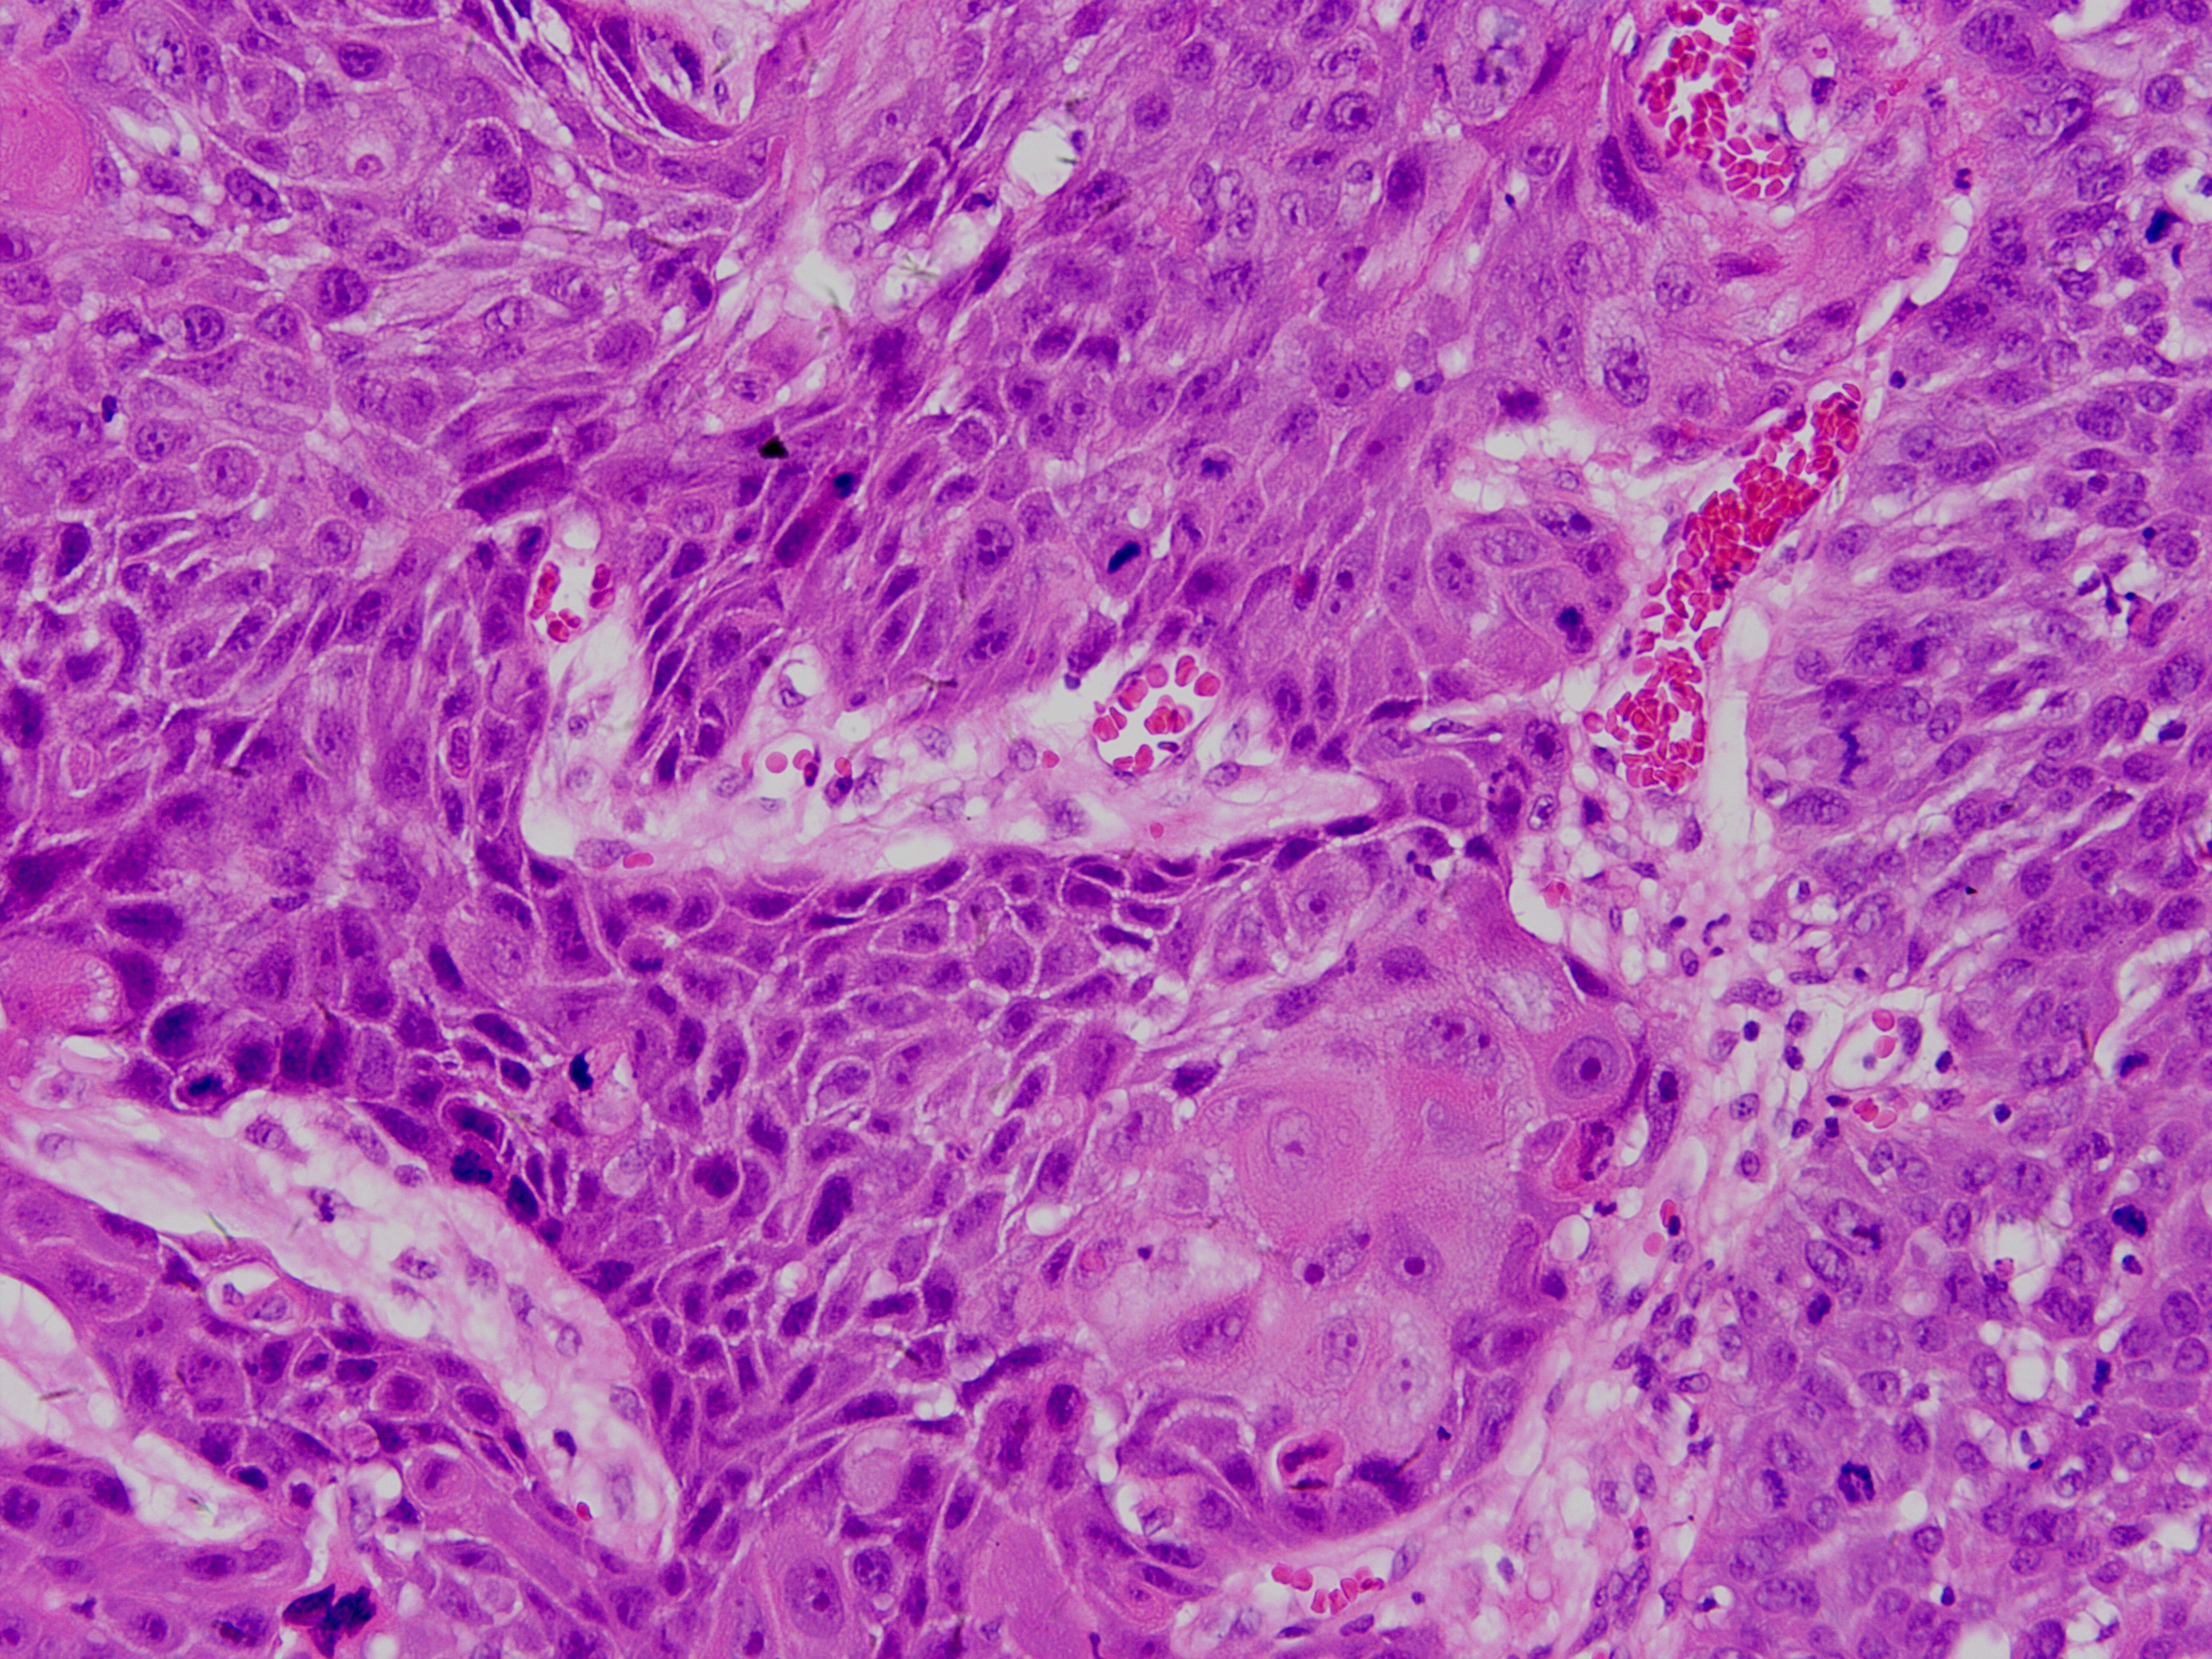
View 1: original magnification ×200.
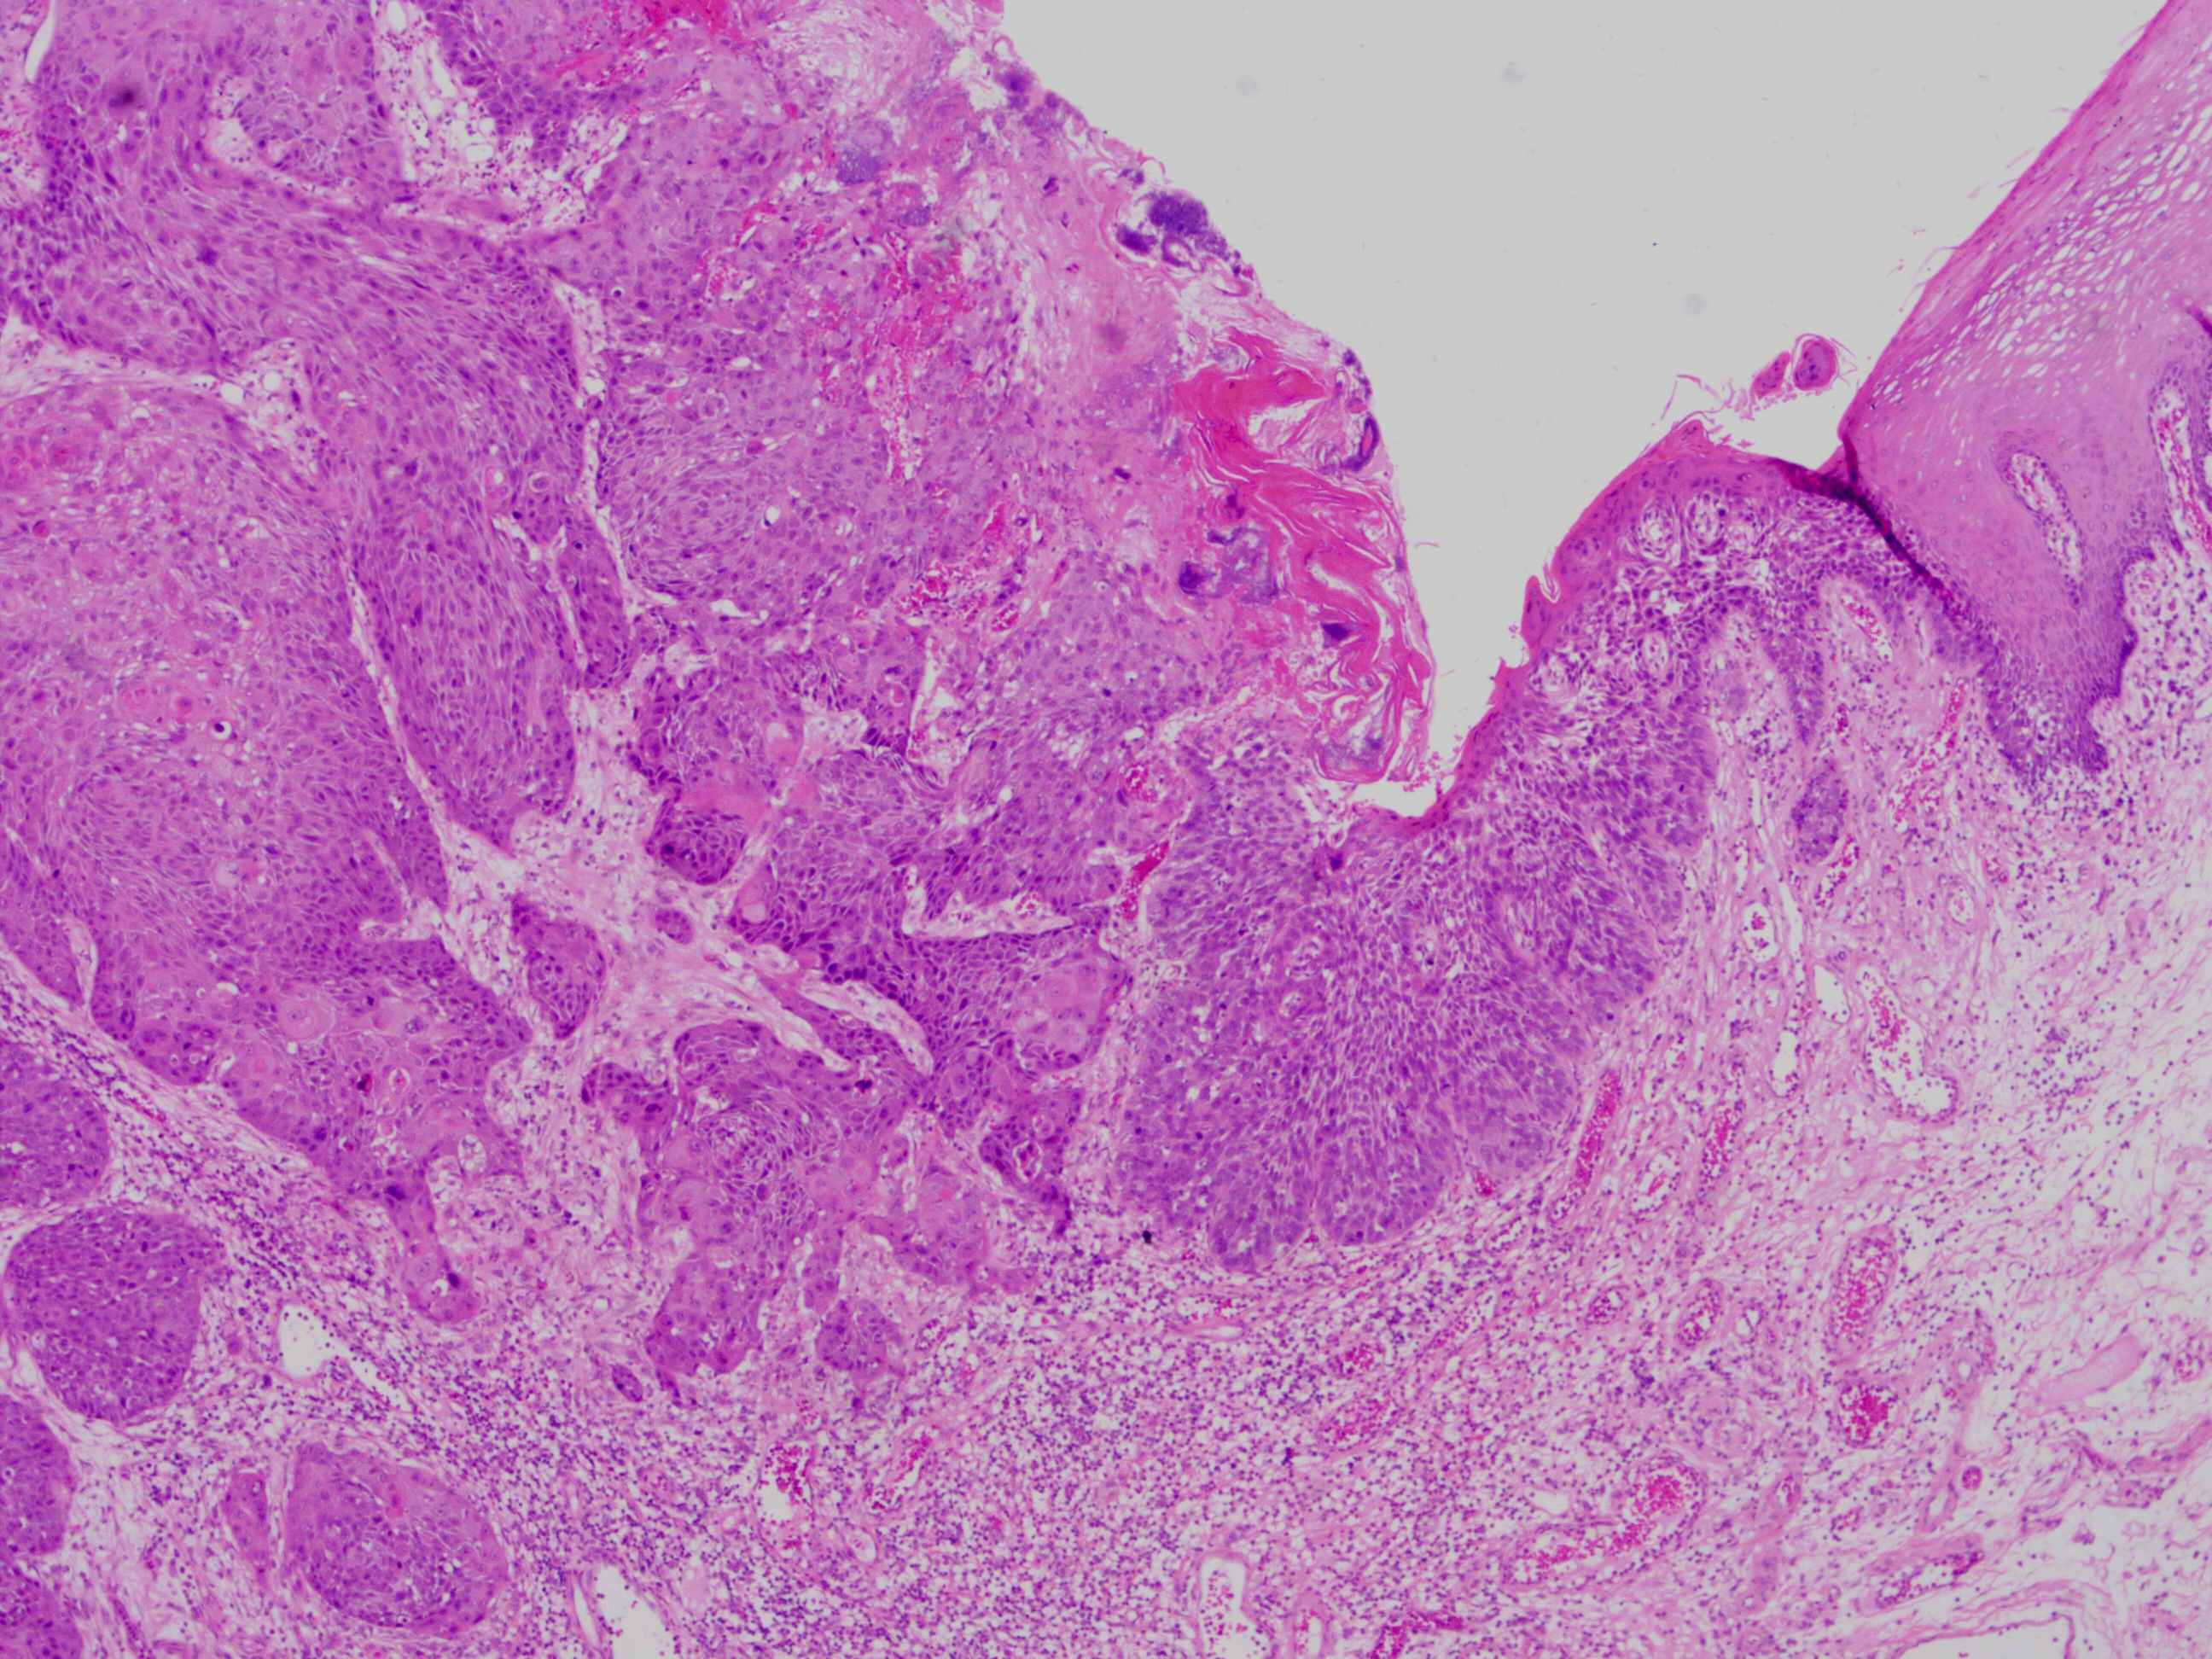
View 2: original magnification ×40.
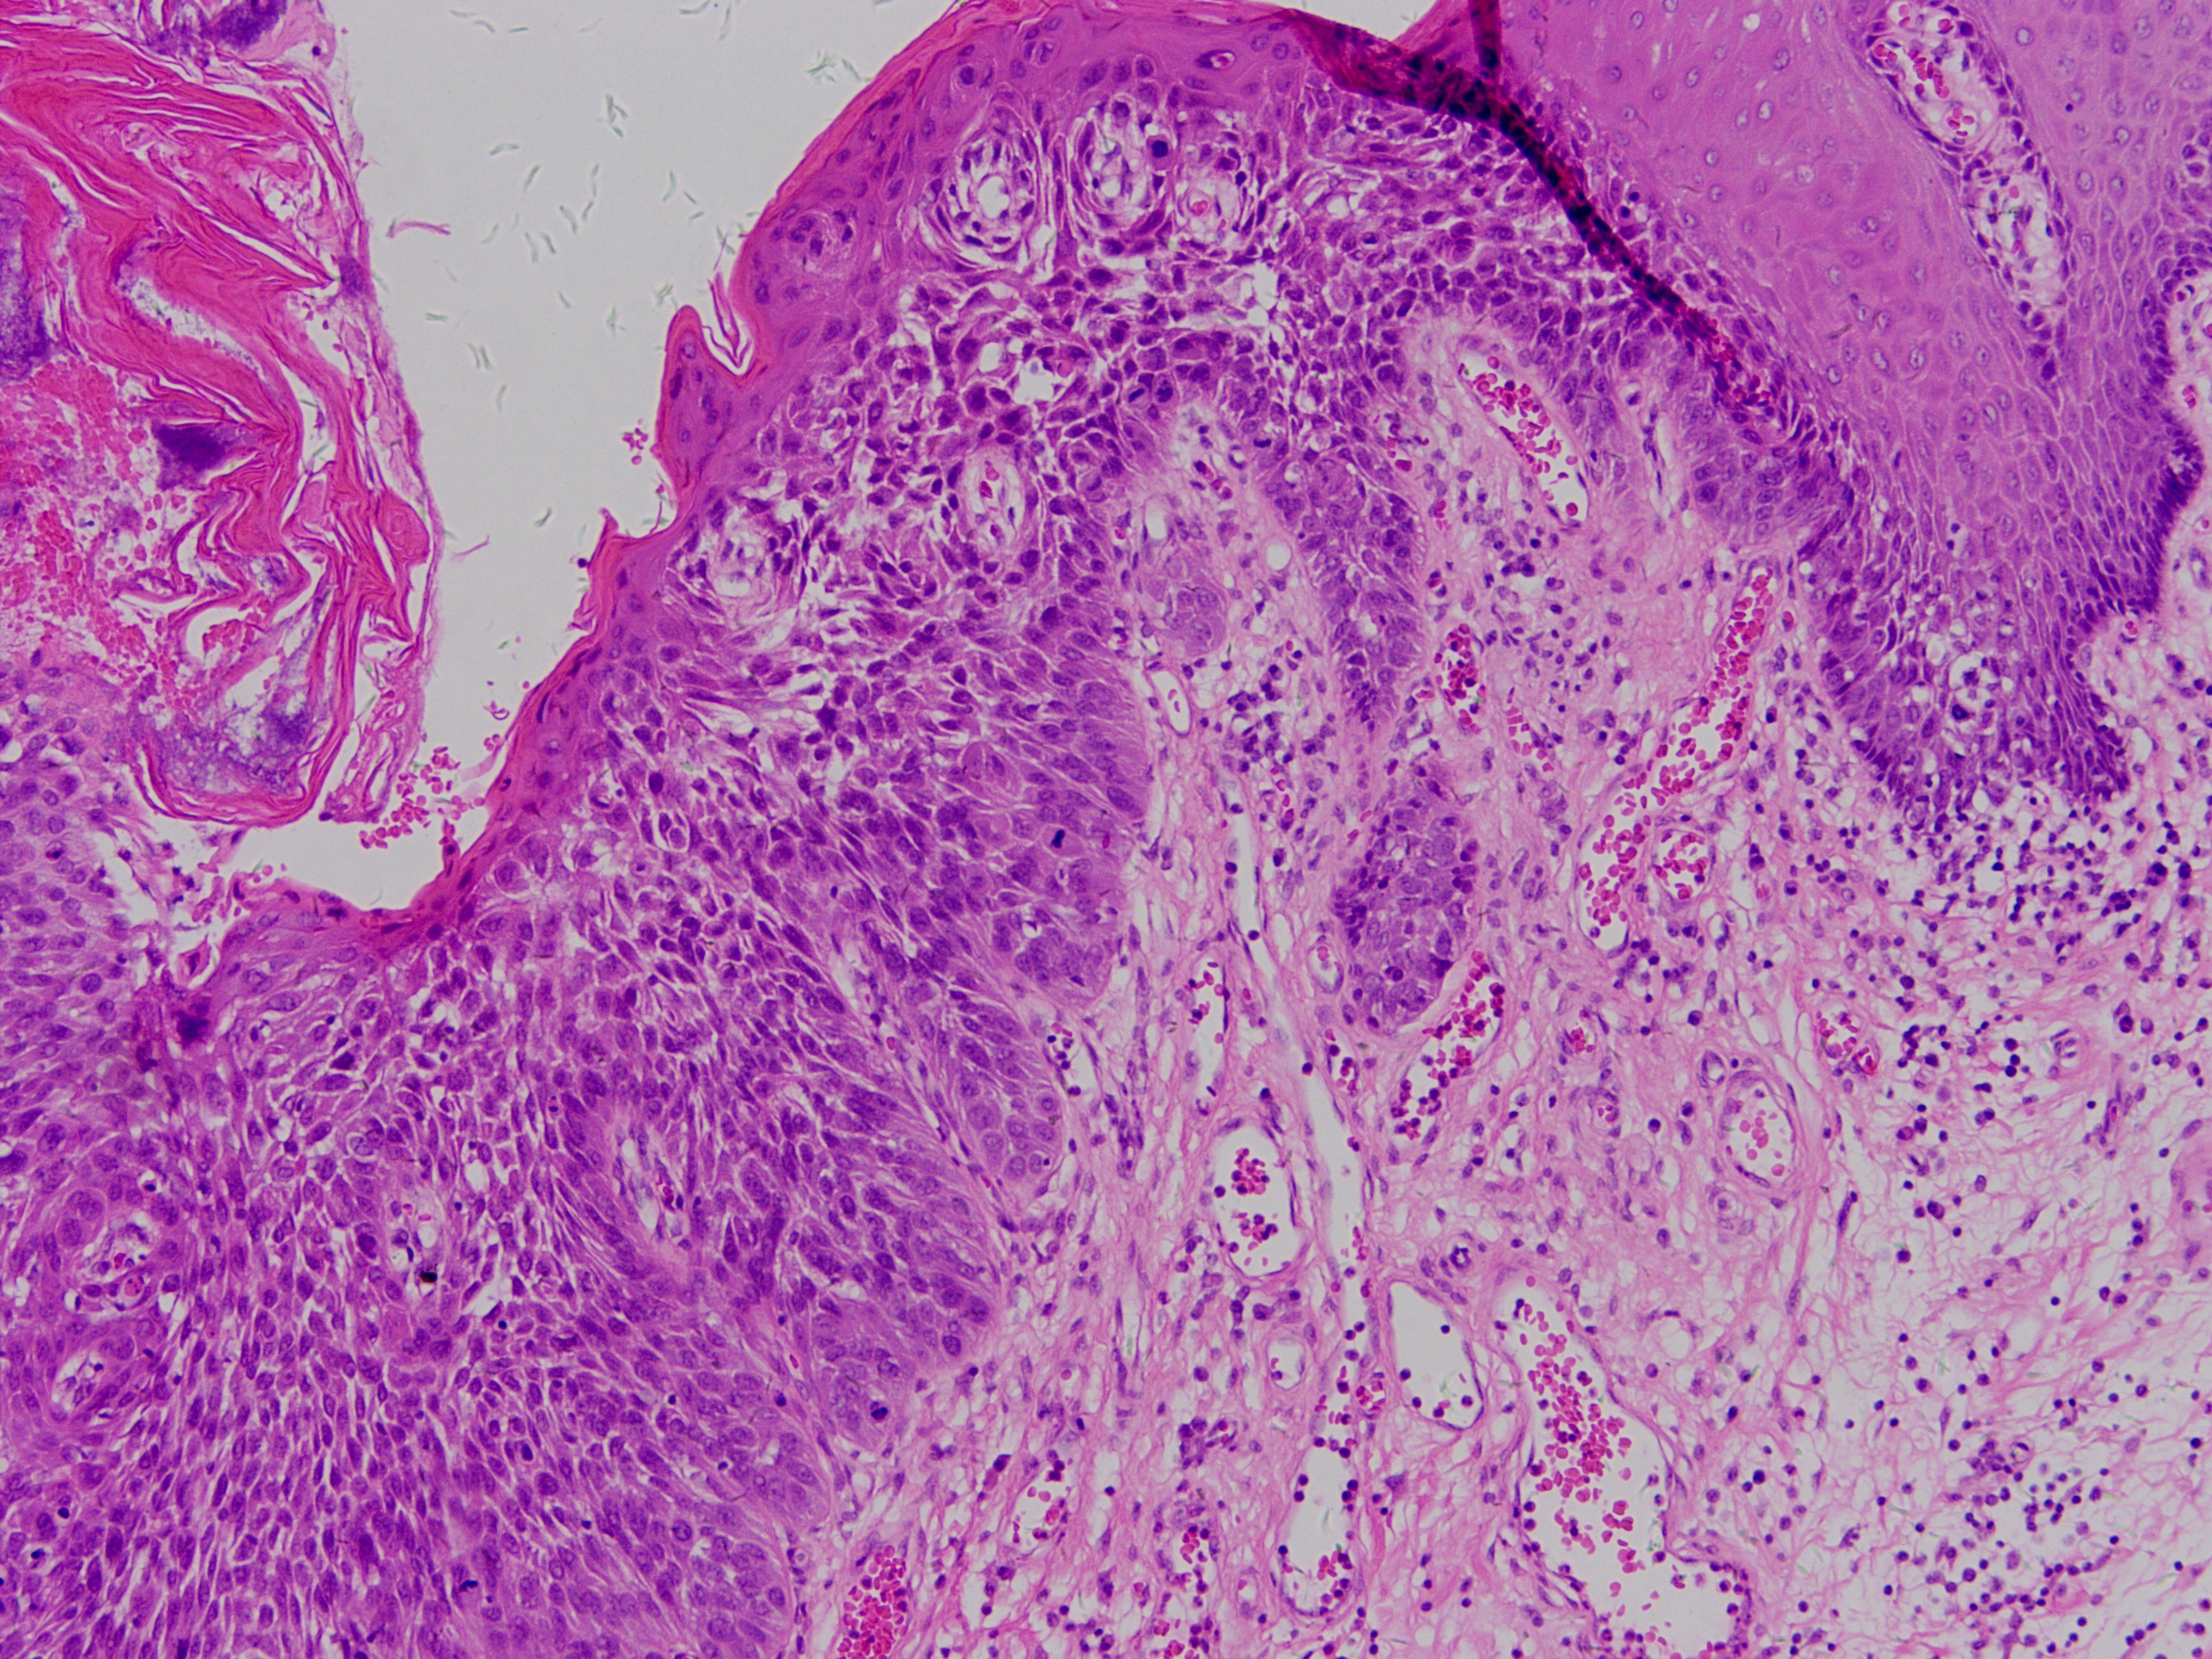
View 3: original magnification ×100.
Formalin-fixed, paraffin-embedded tissue from the tongue, stained with H&E; three microscope photos from the lesion.
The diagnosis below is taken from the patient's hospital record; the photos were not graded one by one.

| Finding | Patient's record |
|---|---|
| Diagnosis | oral squamous cell carcinoma |
| Differentiation | moderately differentiated |